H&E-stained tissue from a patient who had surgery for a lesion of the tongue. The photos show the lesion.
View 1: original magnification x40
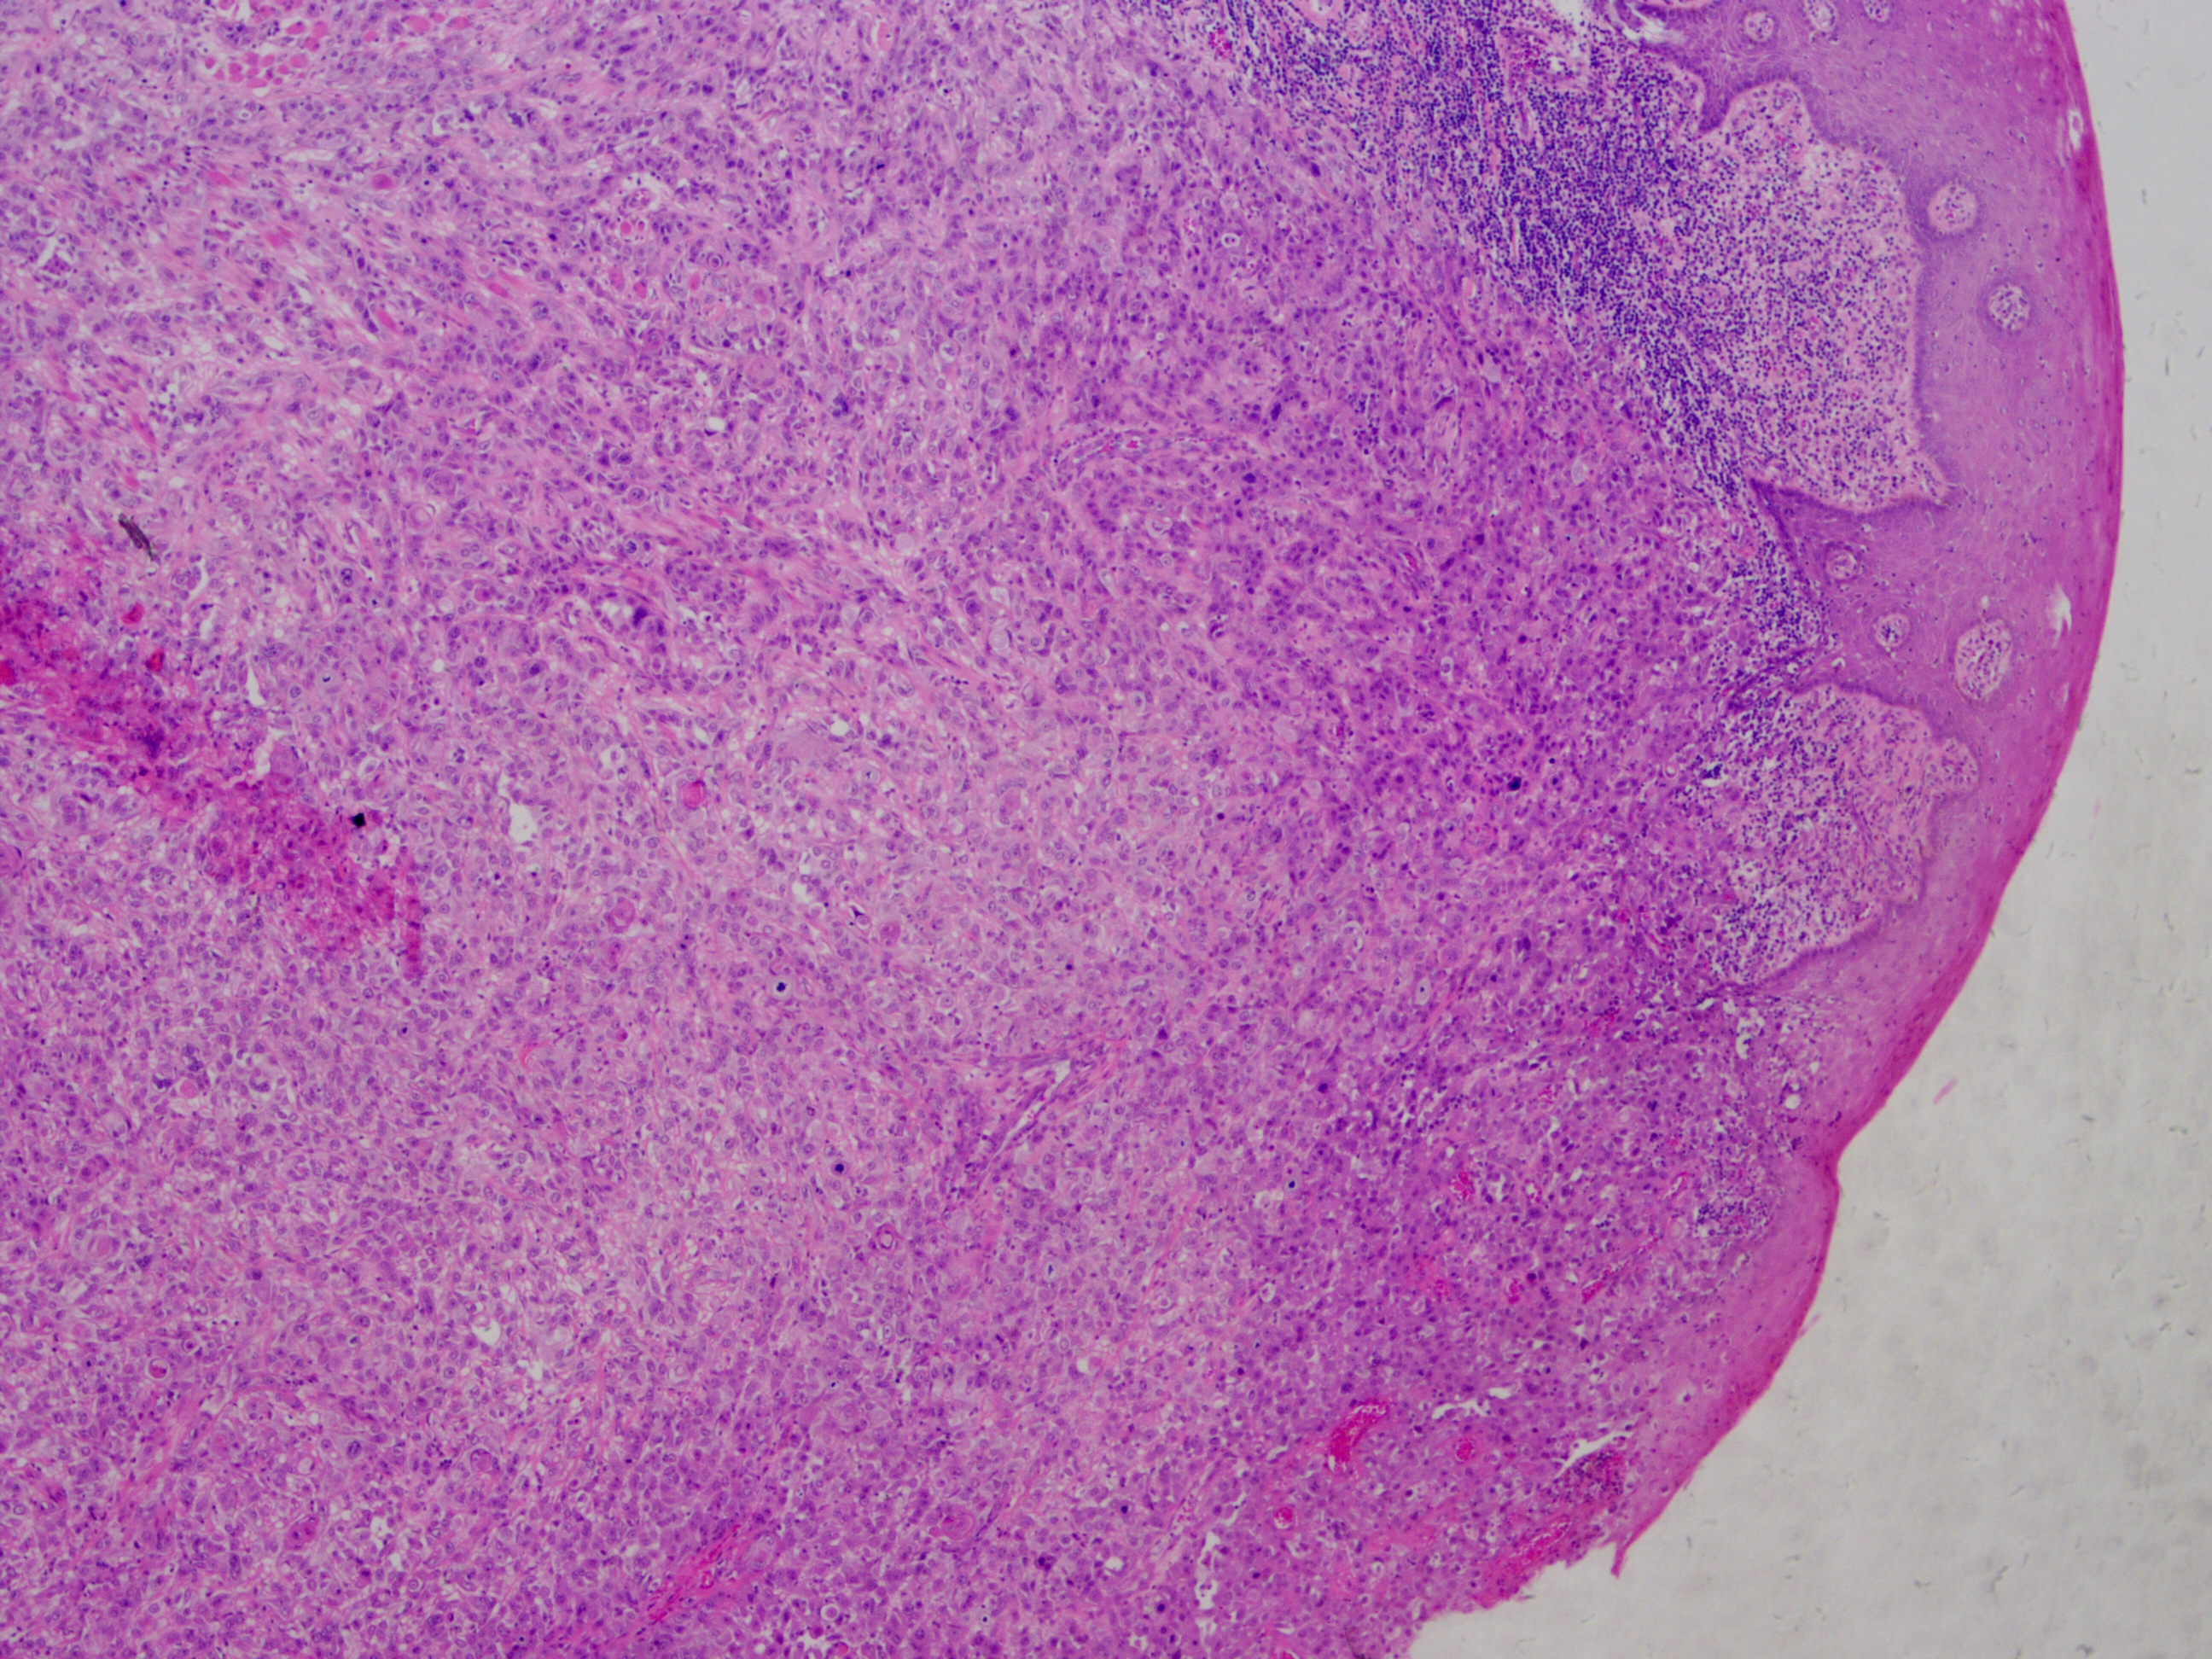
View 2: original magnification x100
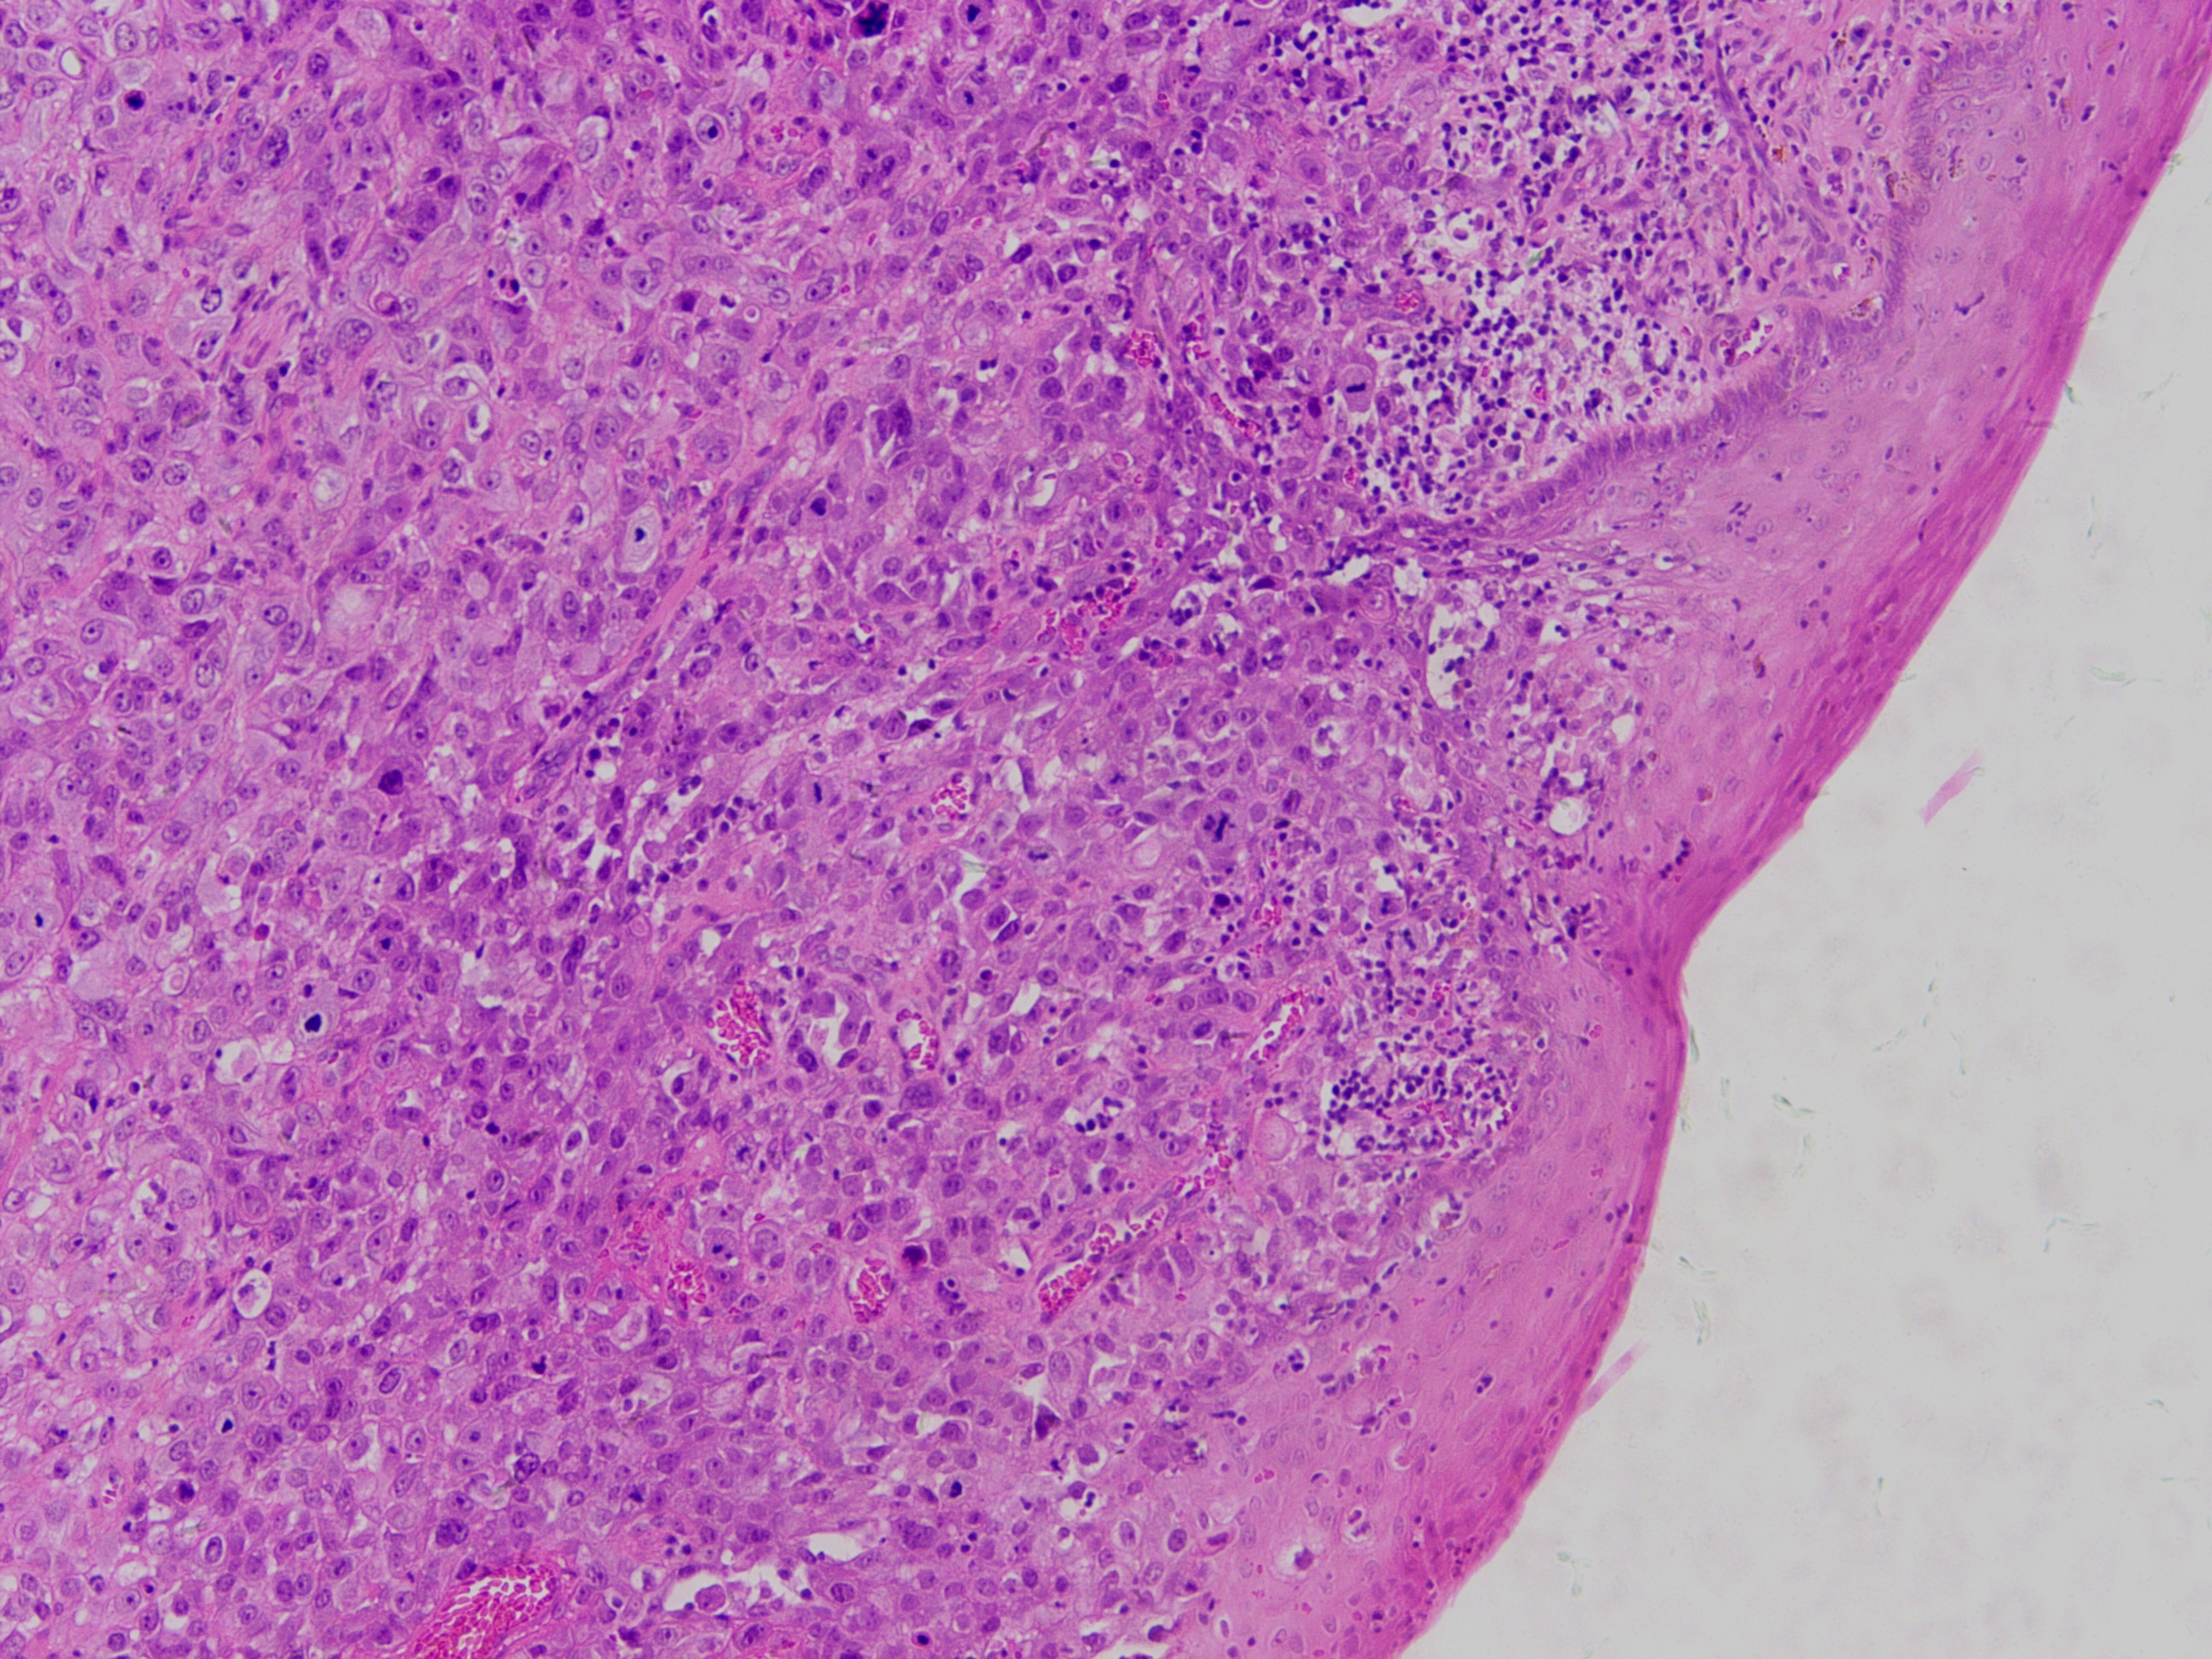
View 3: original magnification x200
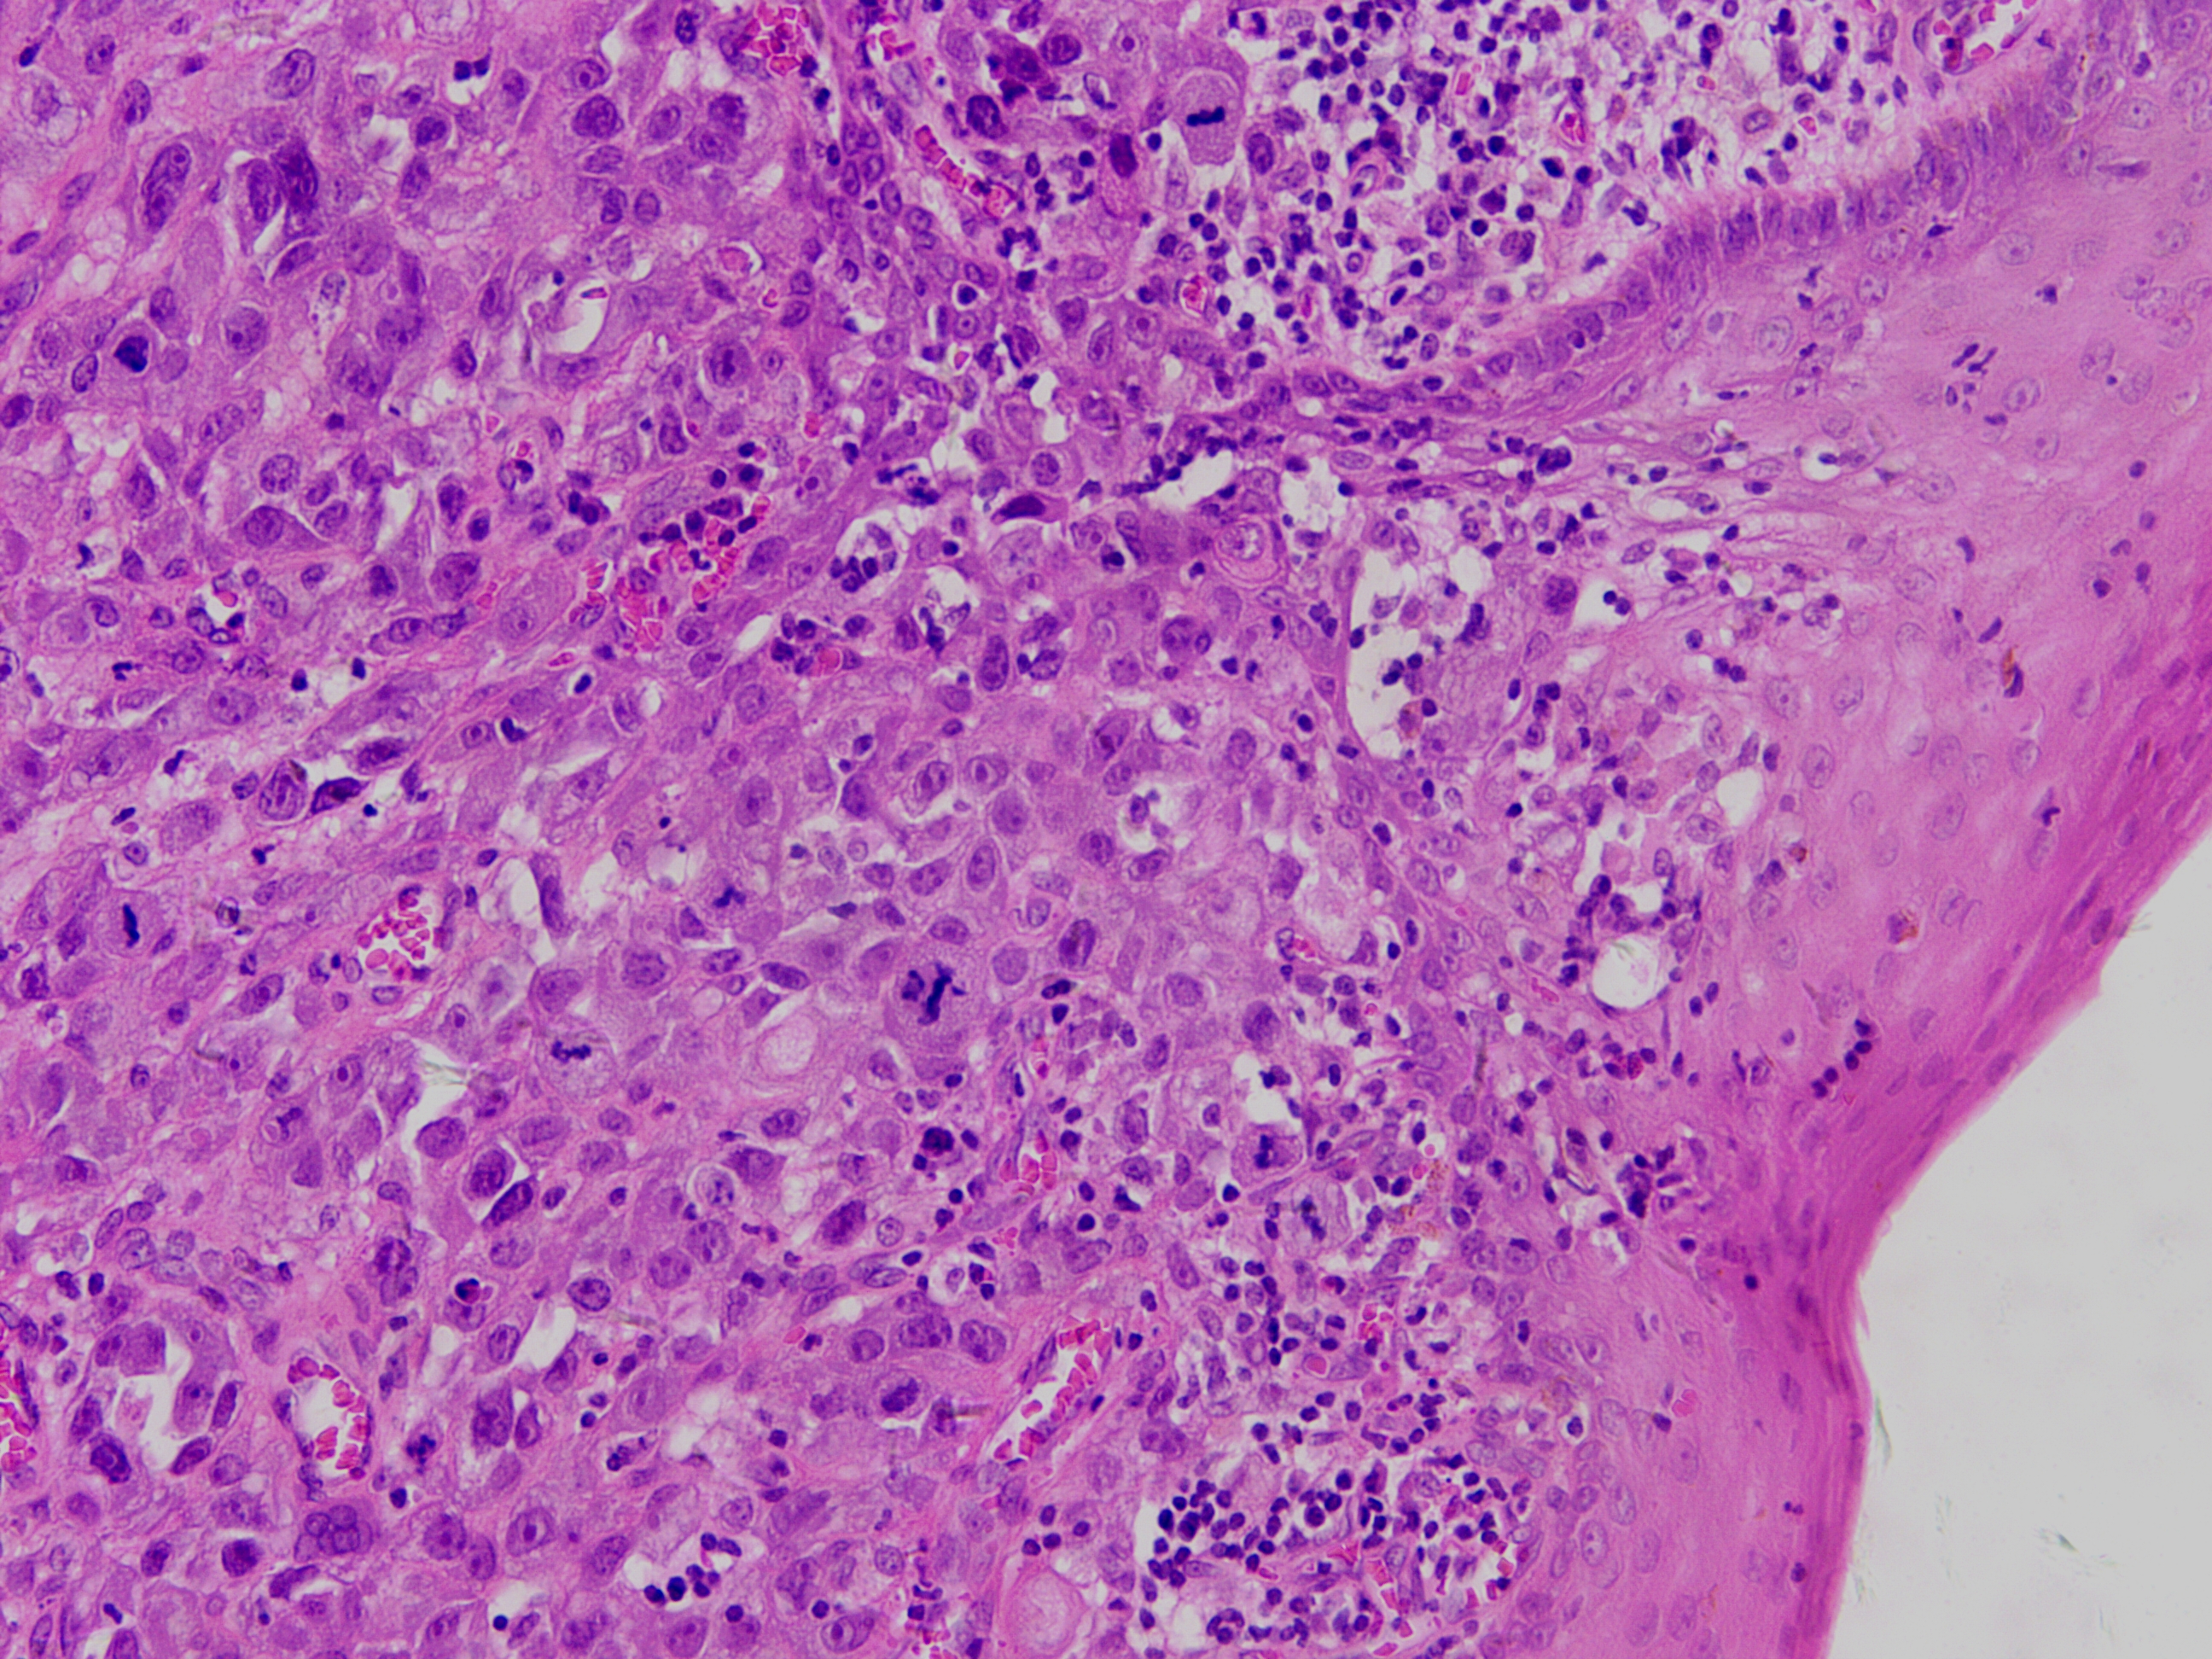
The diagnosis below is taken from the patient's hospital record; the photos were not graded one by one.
The diagnosis is squamous cell carcinoma (SCC), poorly differentiated.